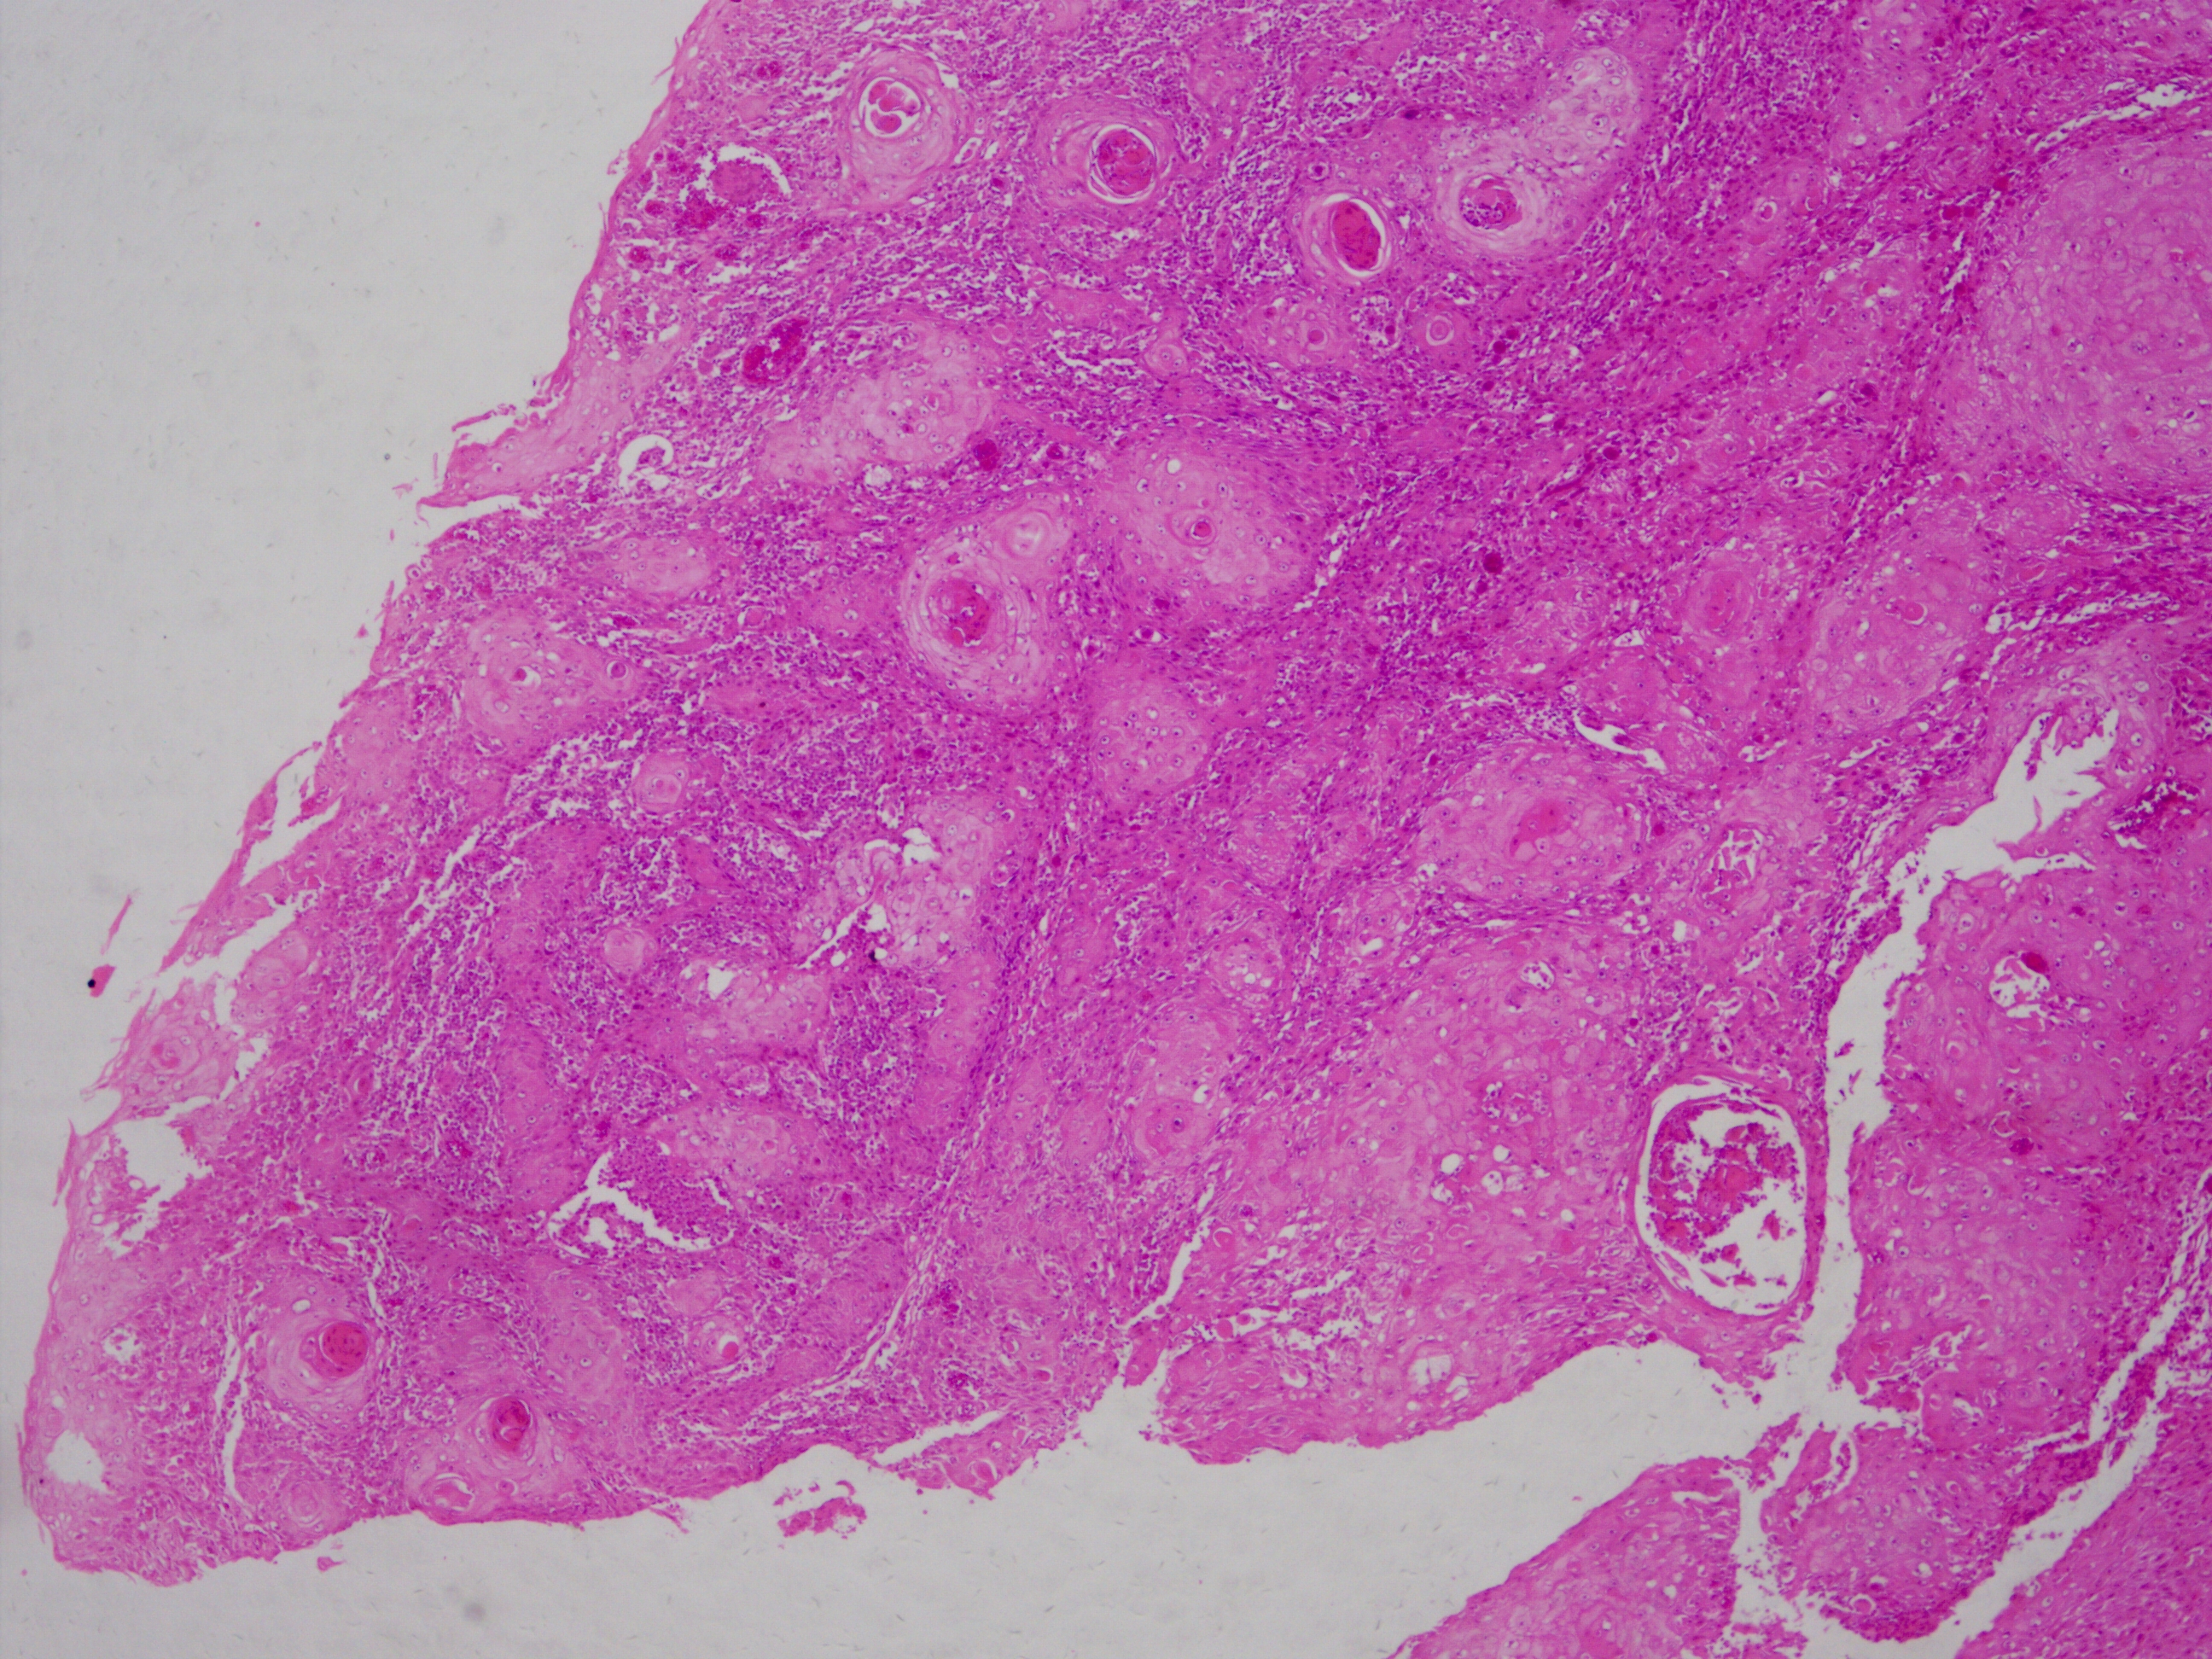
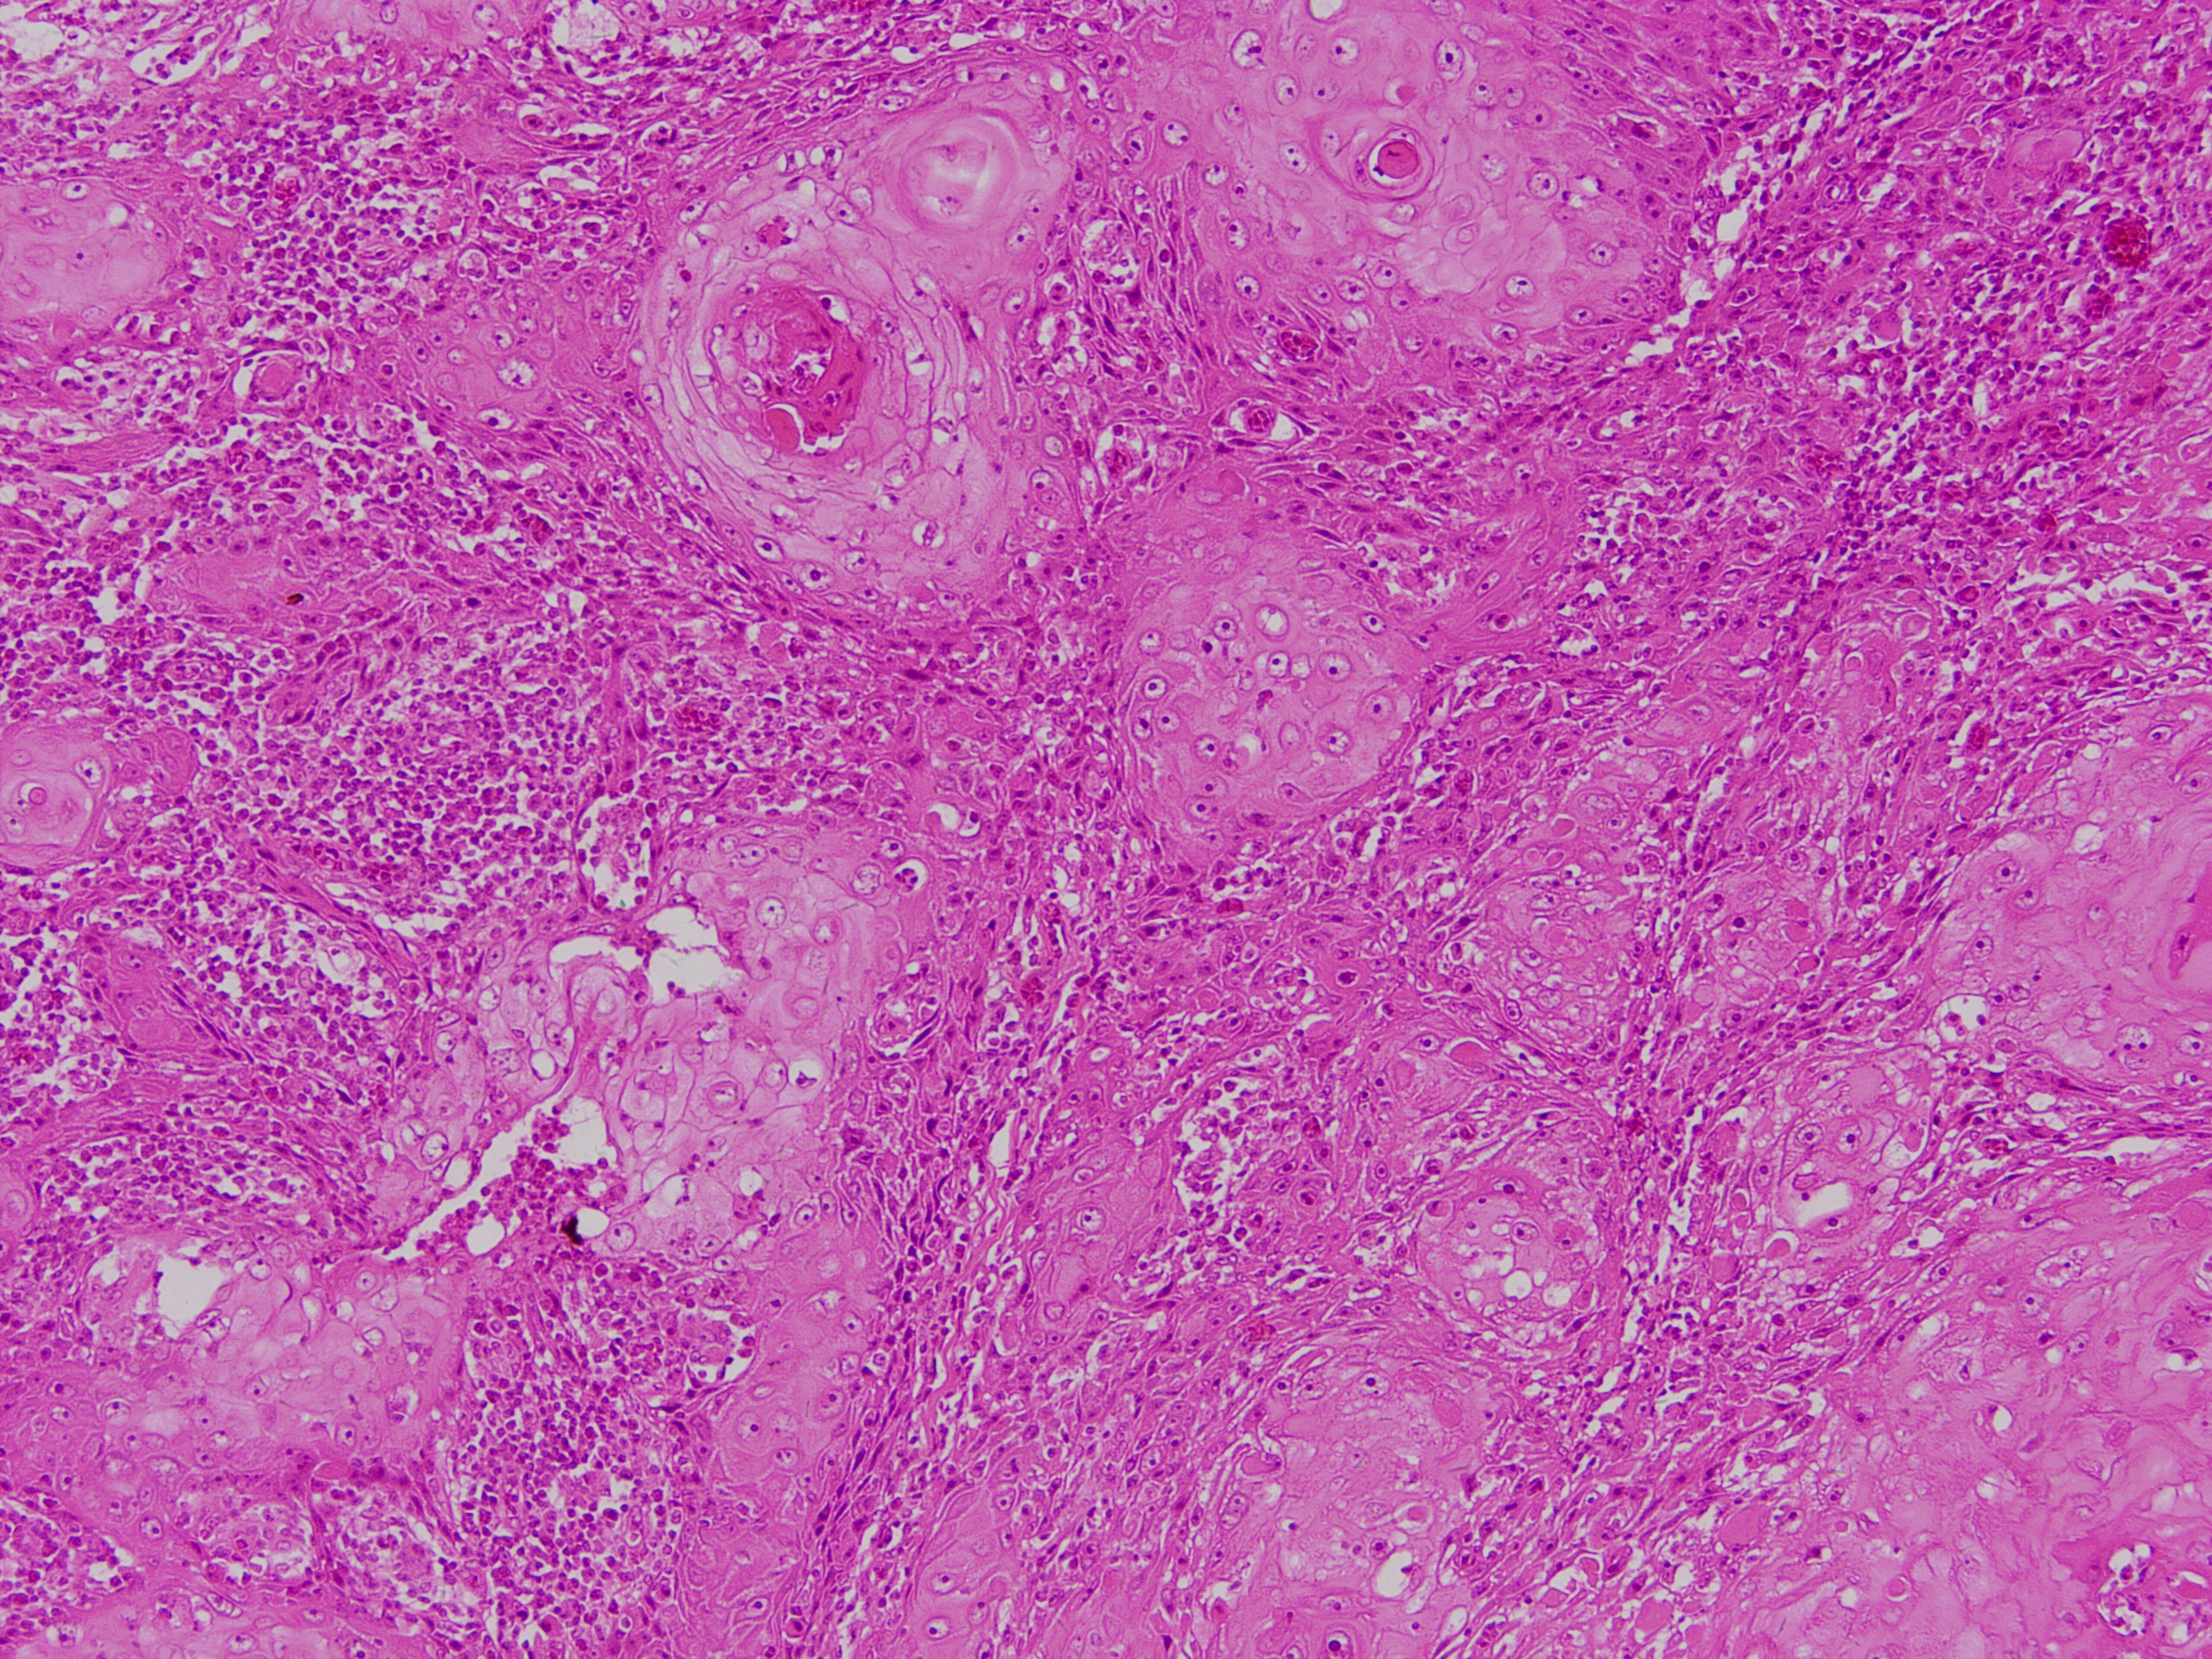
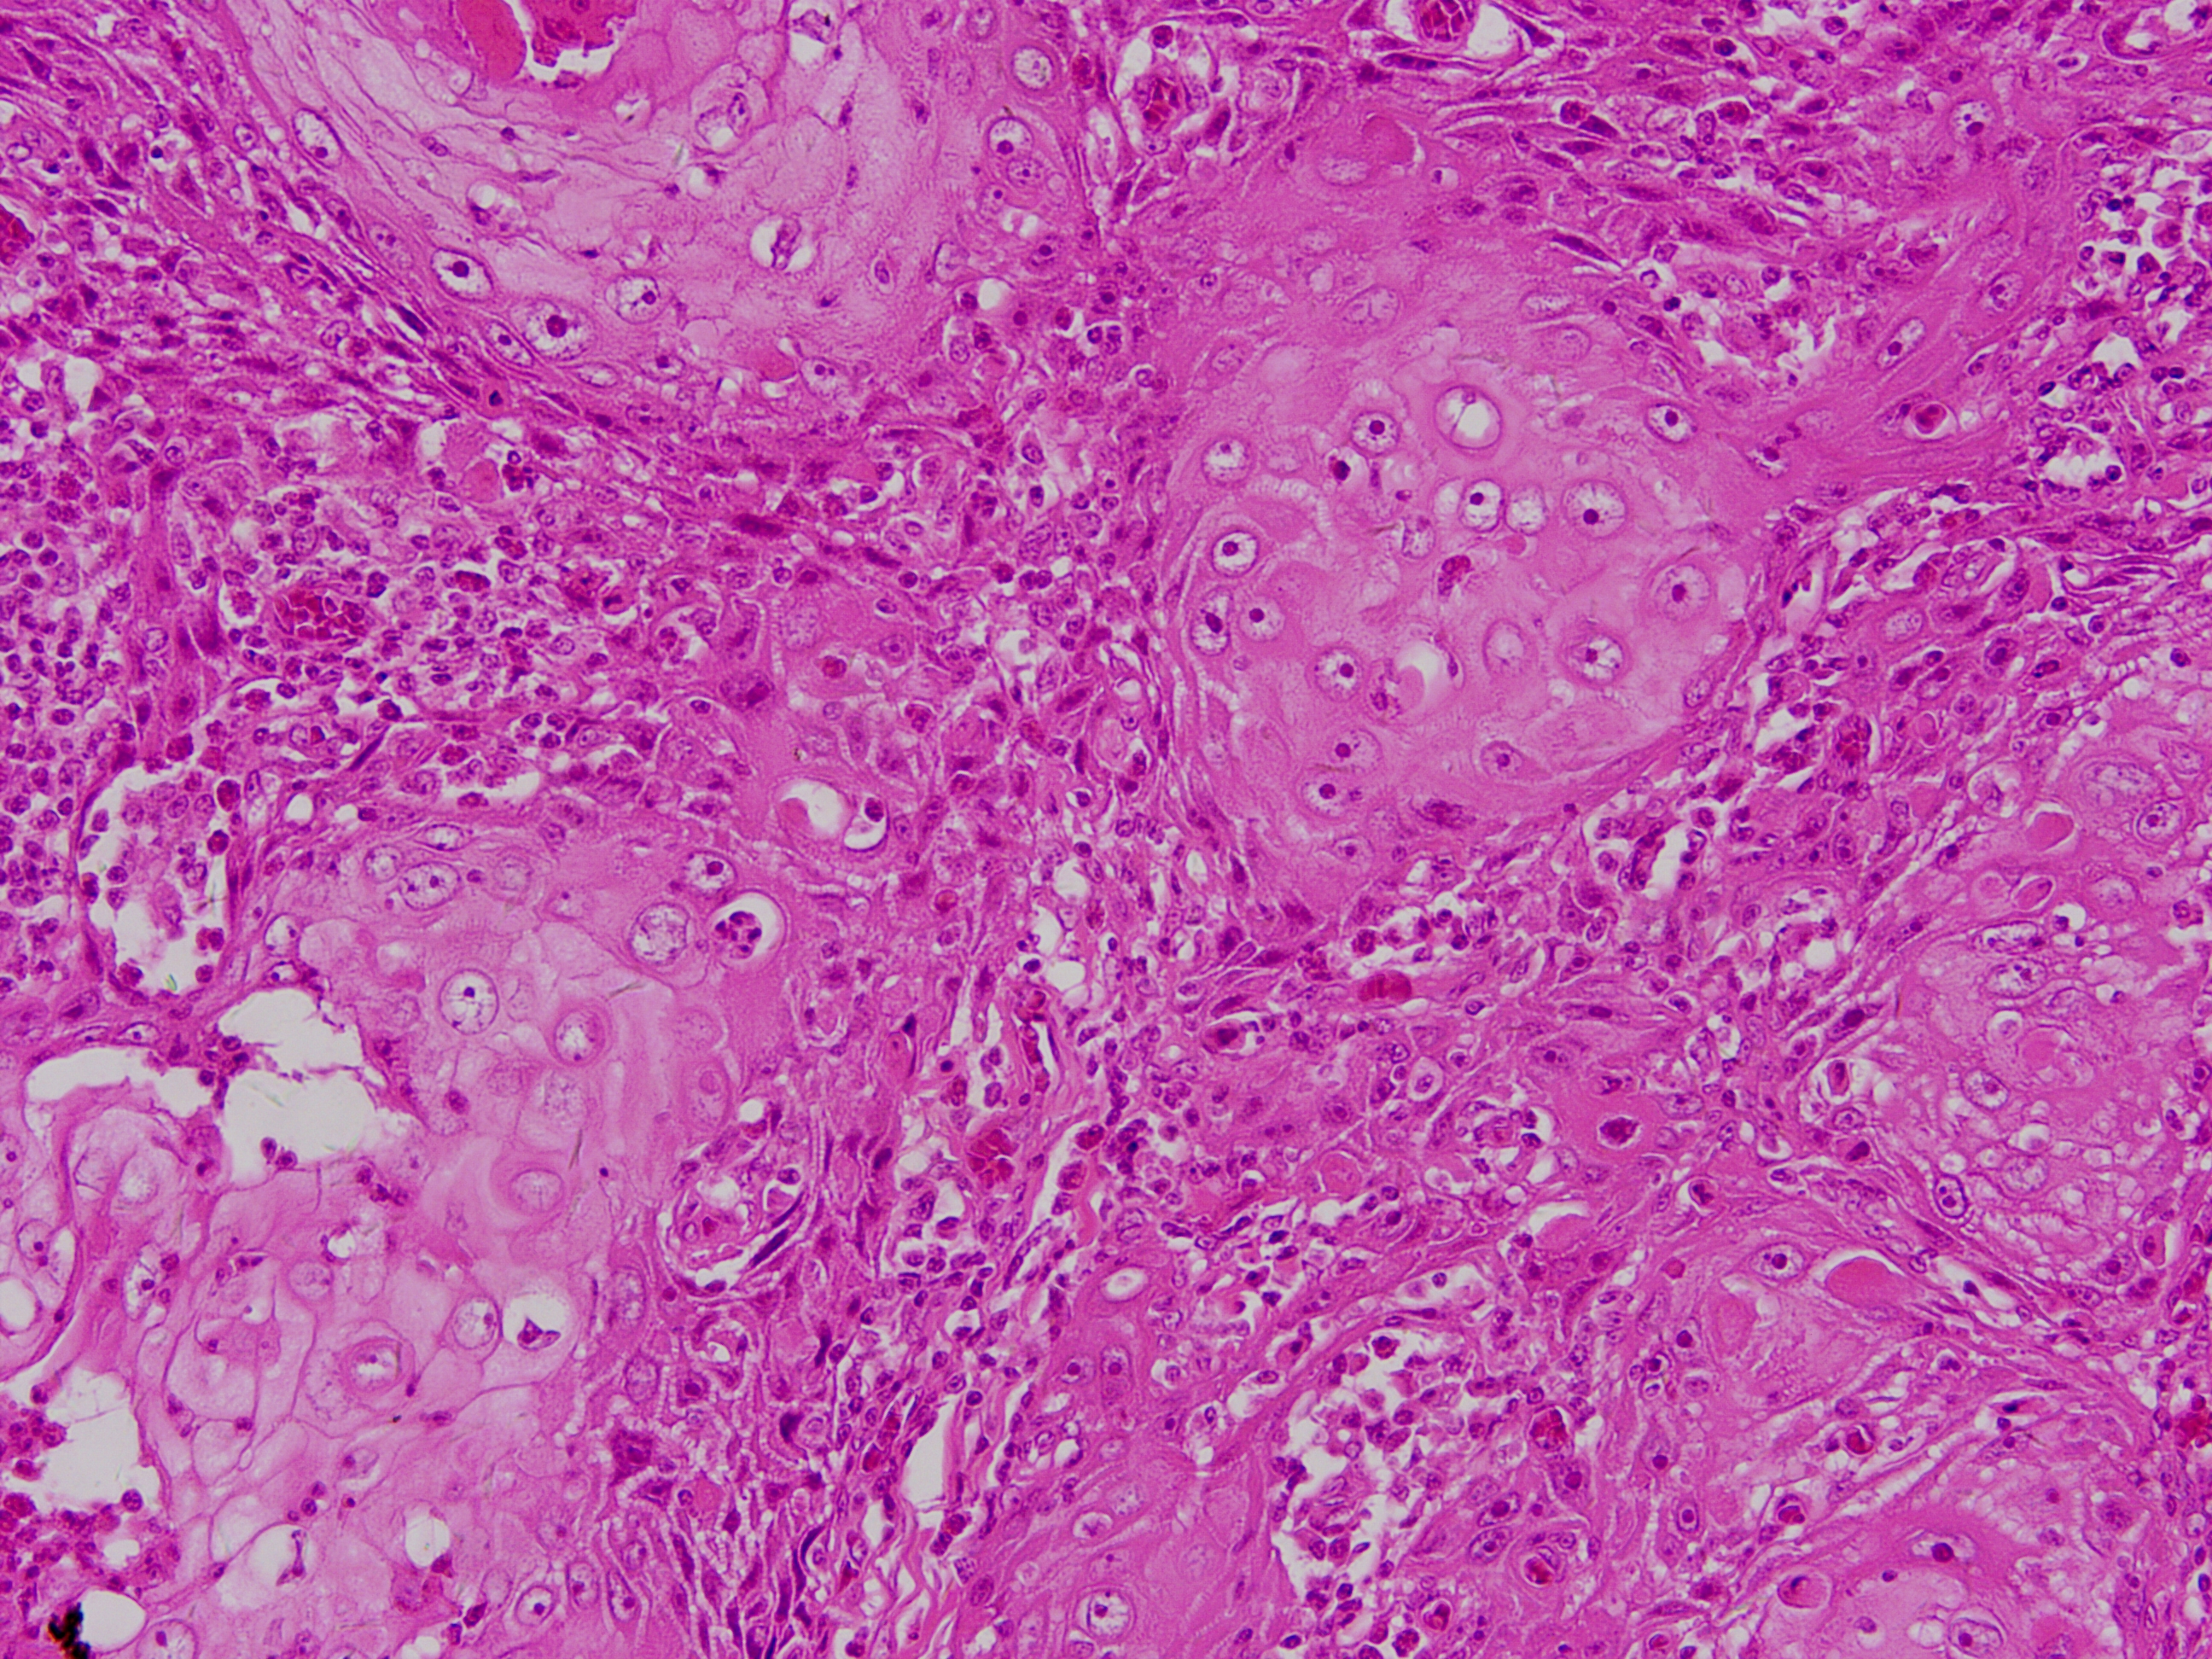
H&E section from the gingiva or jaw showing the core of the tumor at ×40, ×100 and ×200, in that order.
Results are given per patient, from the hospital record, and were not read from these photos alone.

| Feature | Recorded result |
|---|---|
| Diagnosis | squamous cell carcinoma |
| Tumor differentiation | well differentiated |
| Vascular invasion | none recorded |
| Perineural invasion | none recorded |
| Lymph node metastasis | none recorded |
| Resection margin | negative |